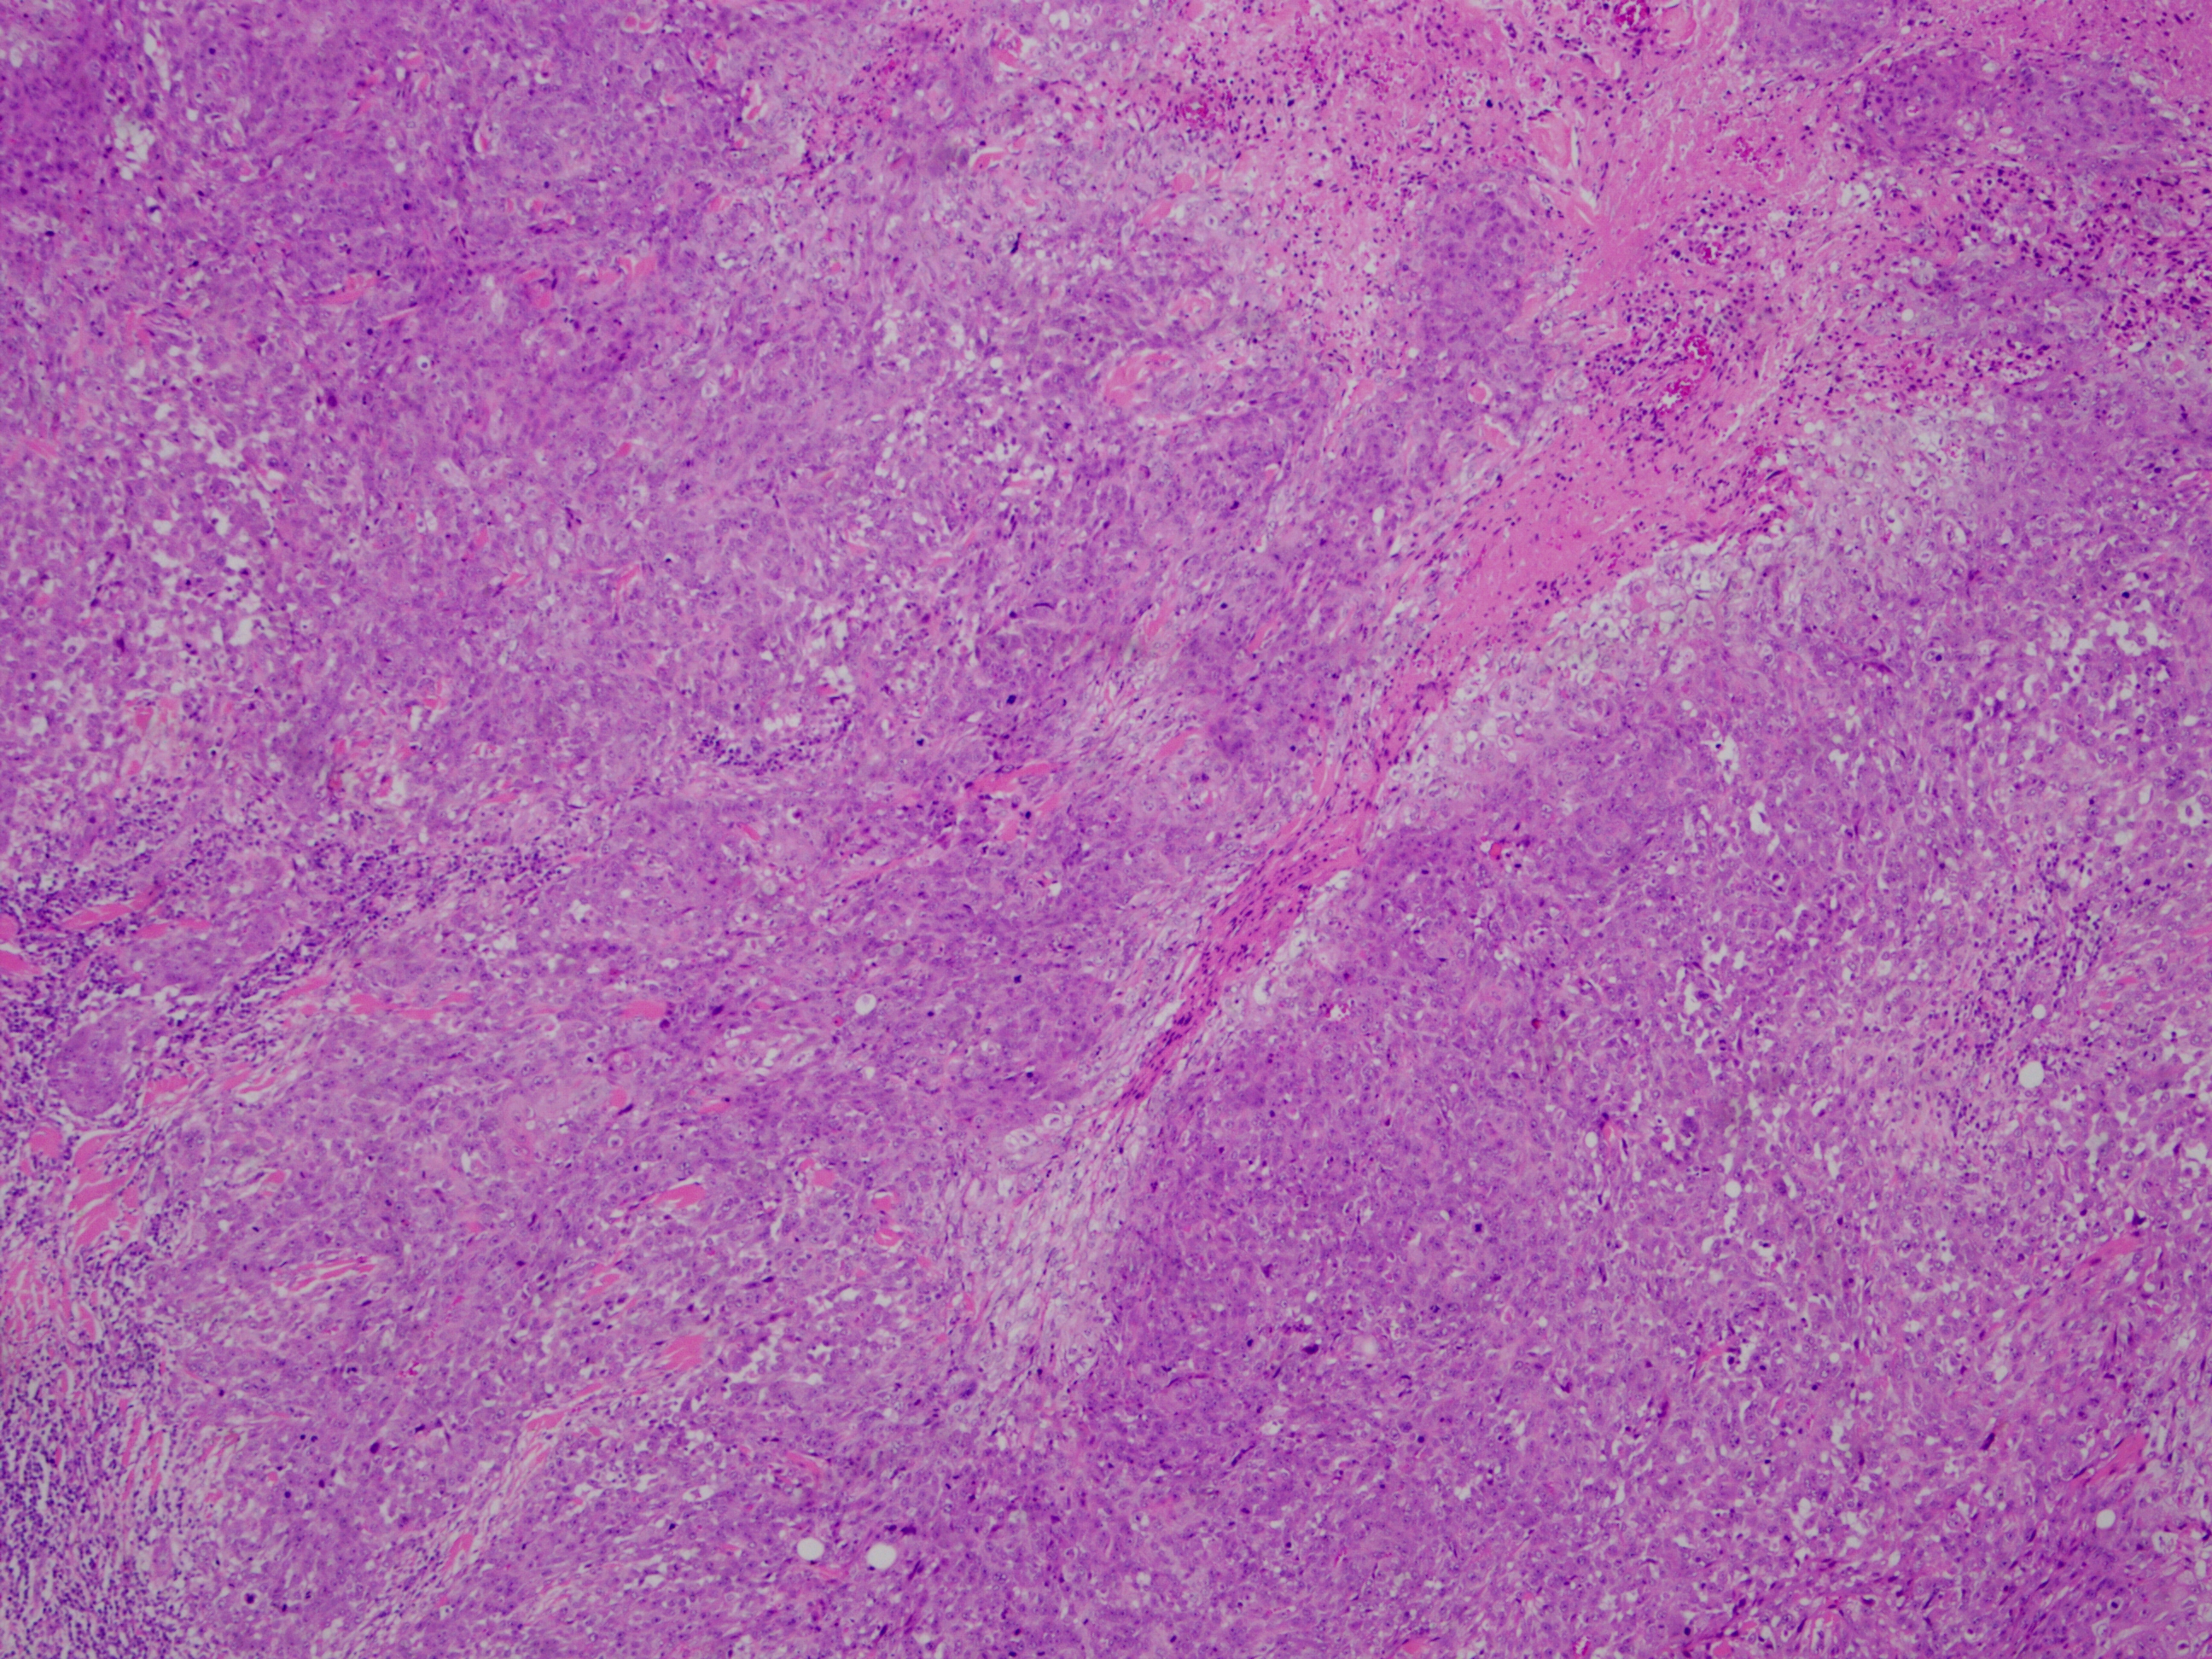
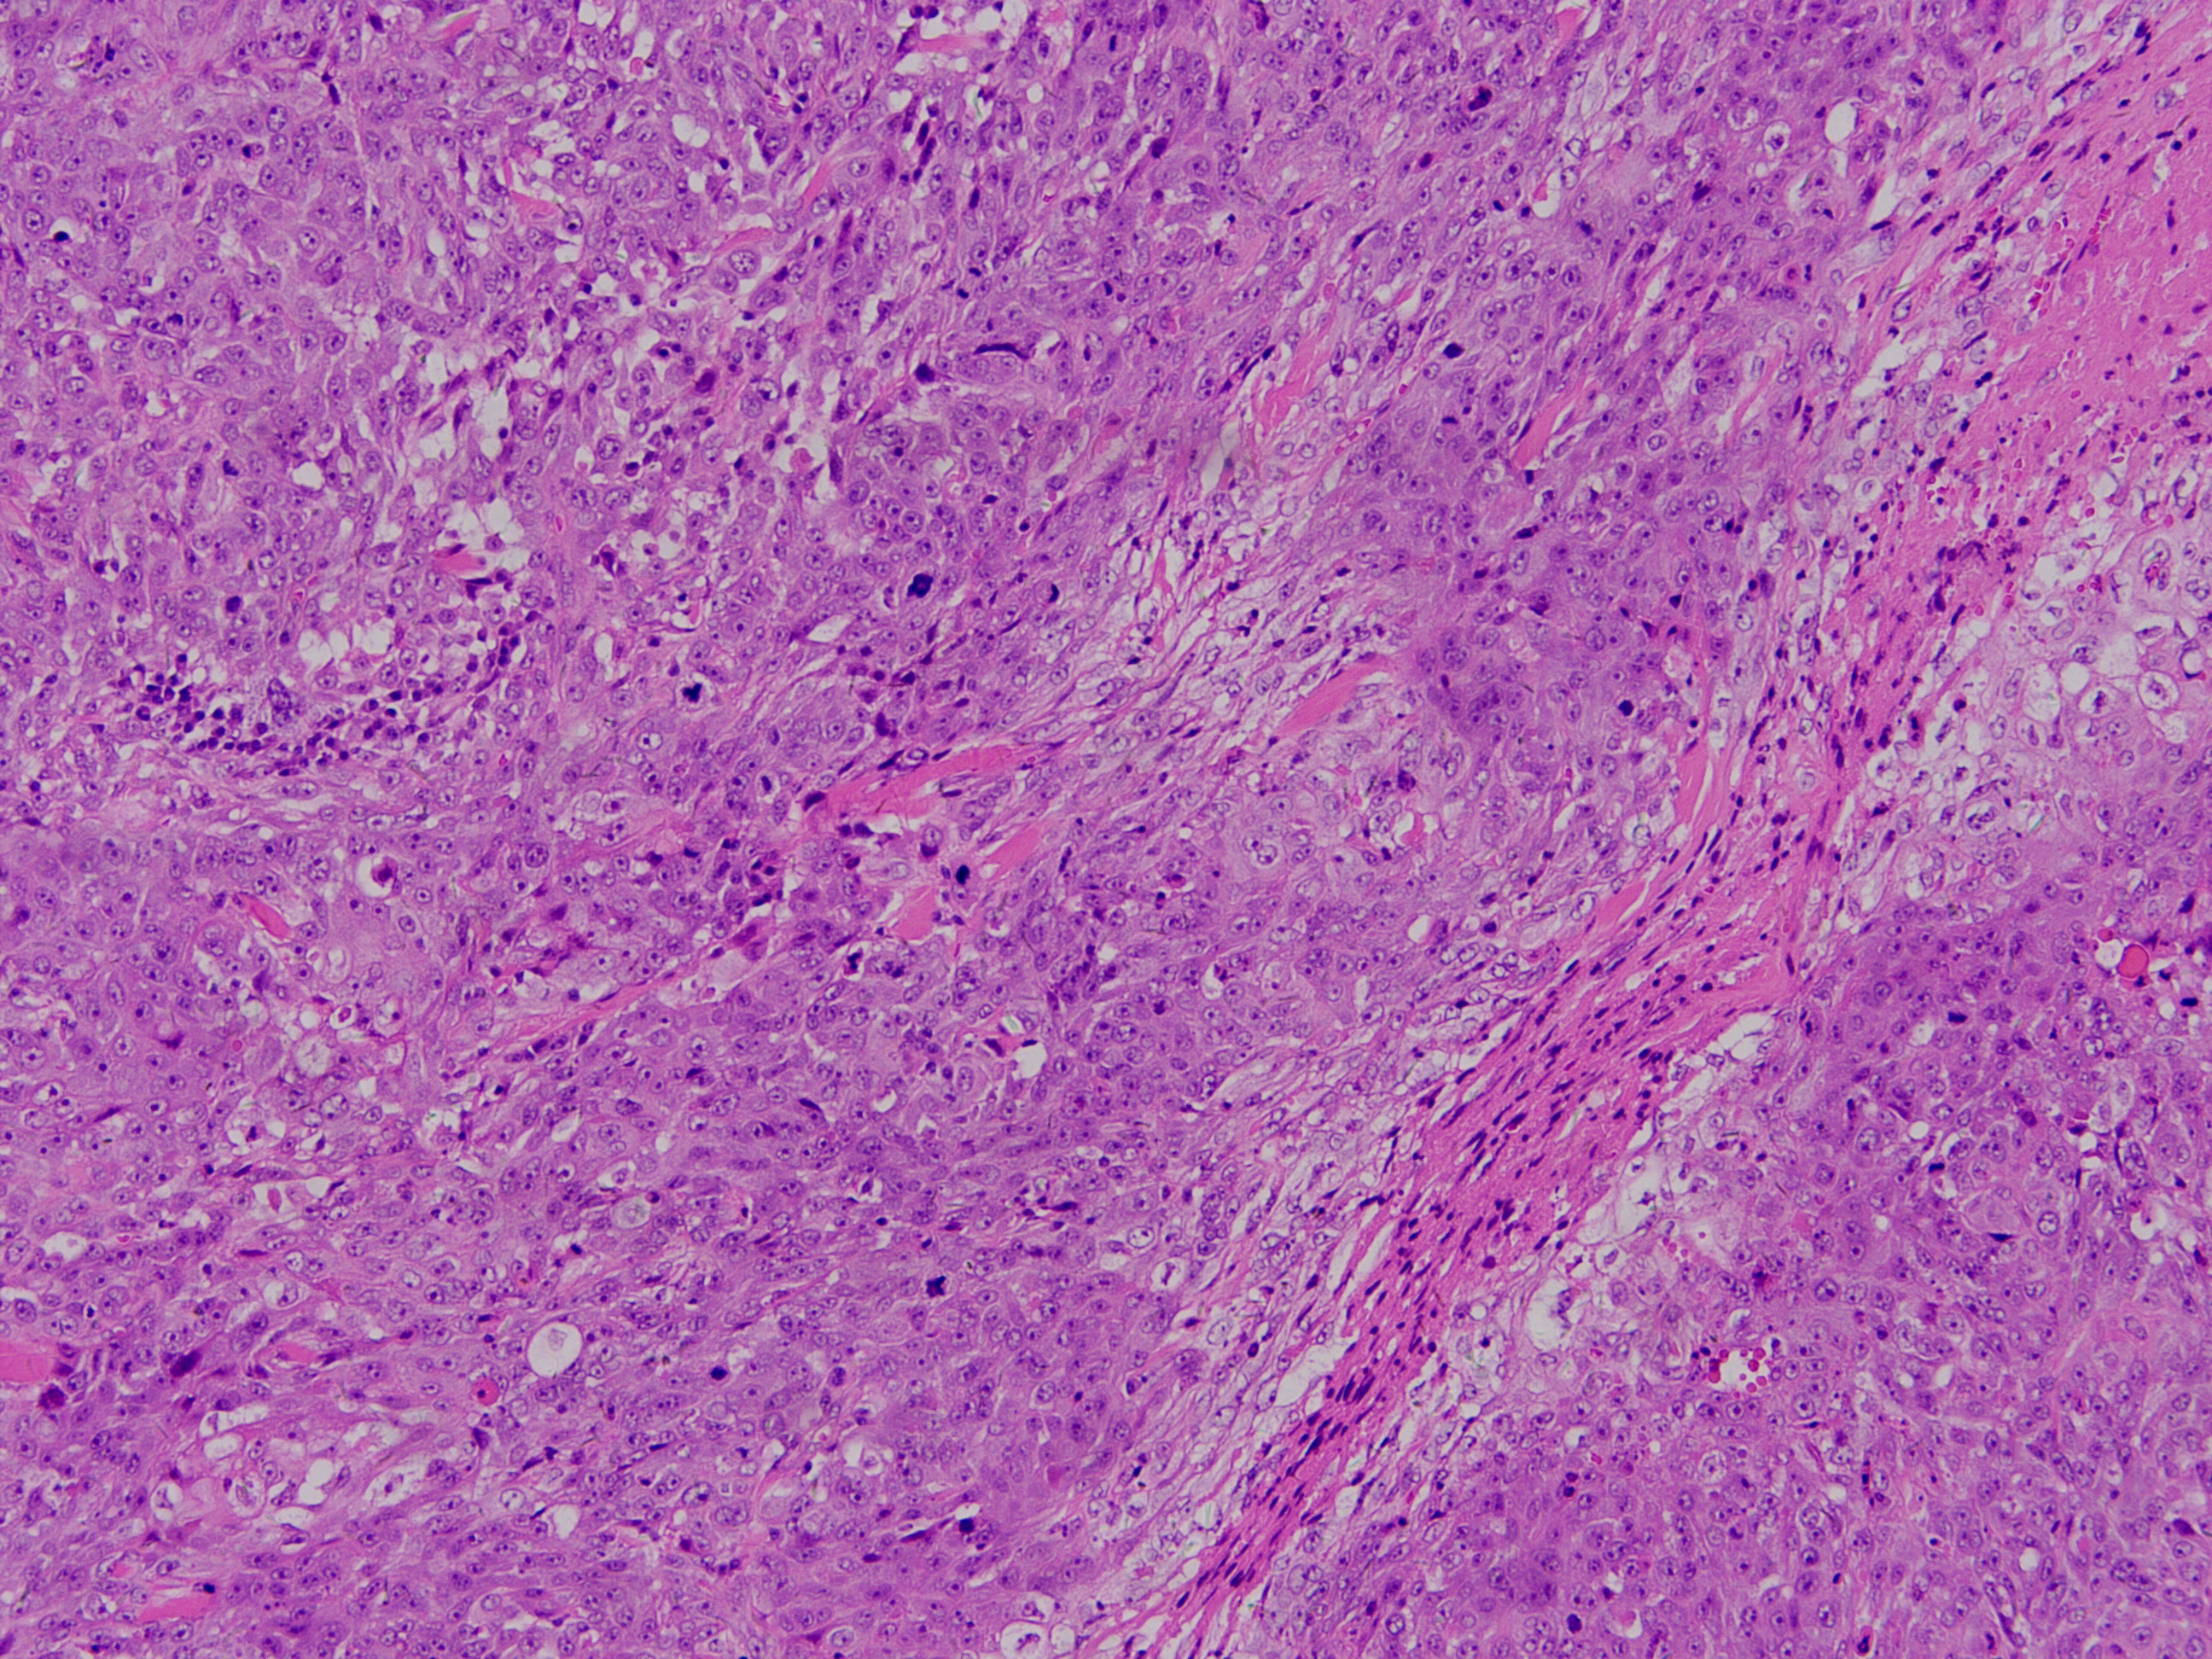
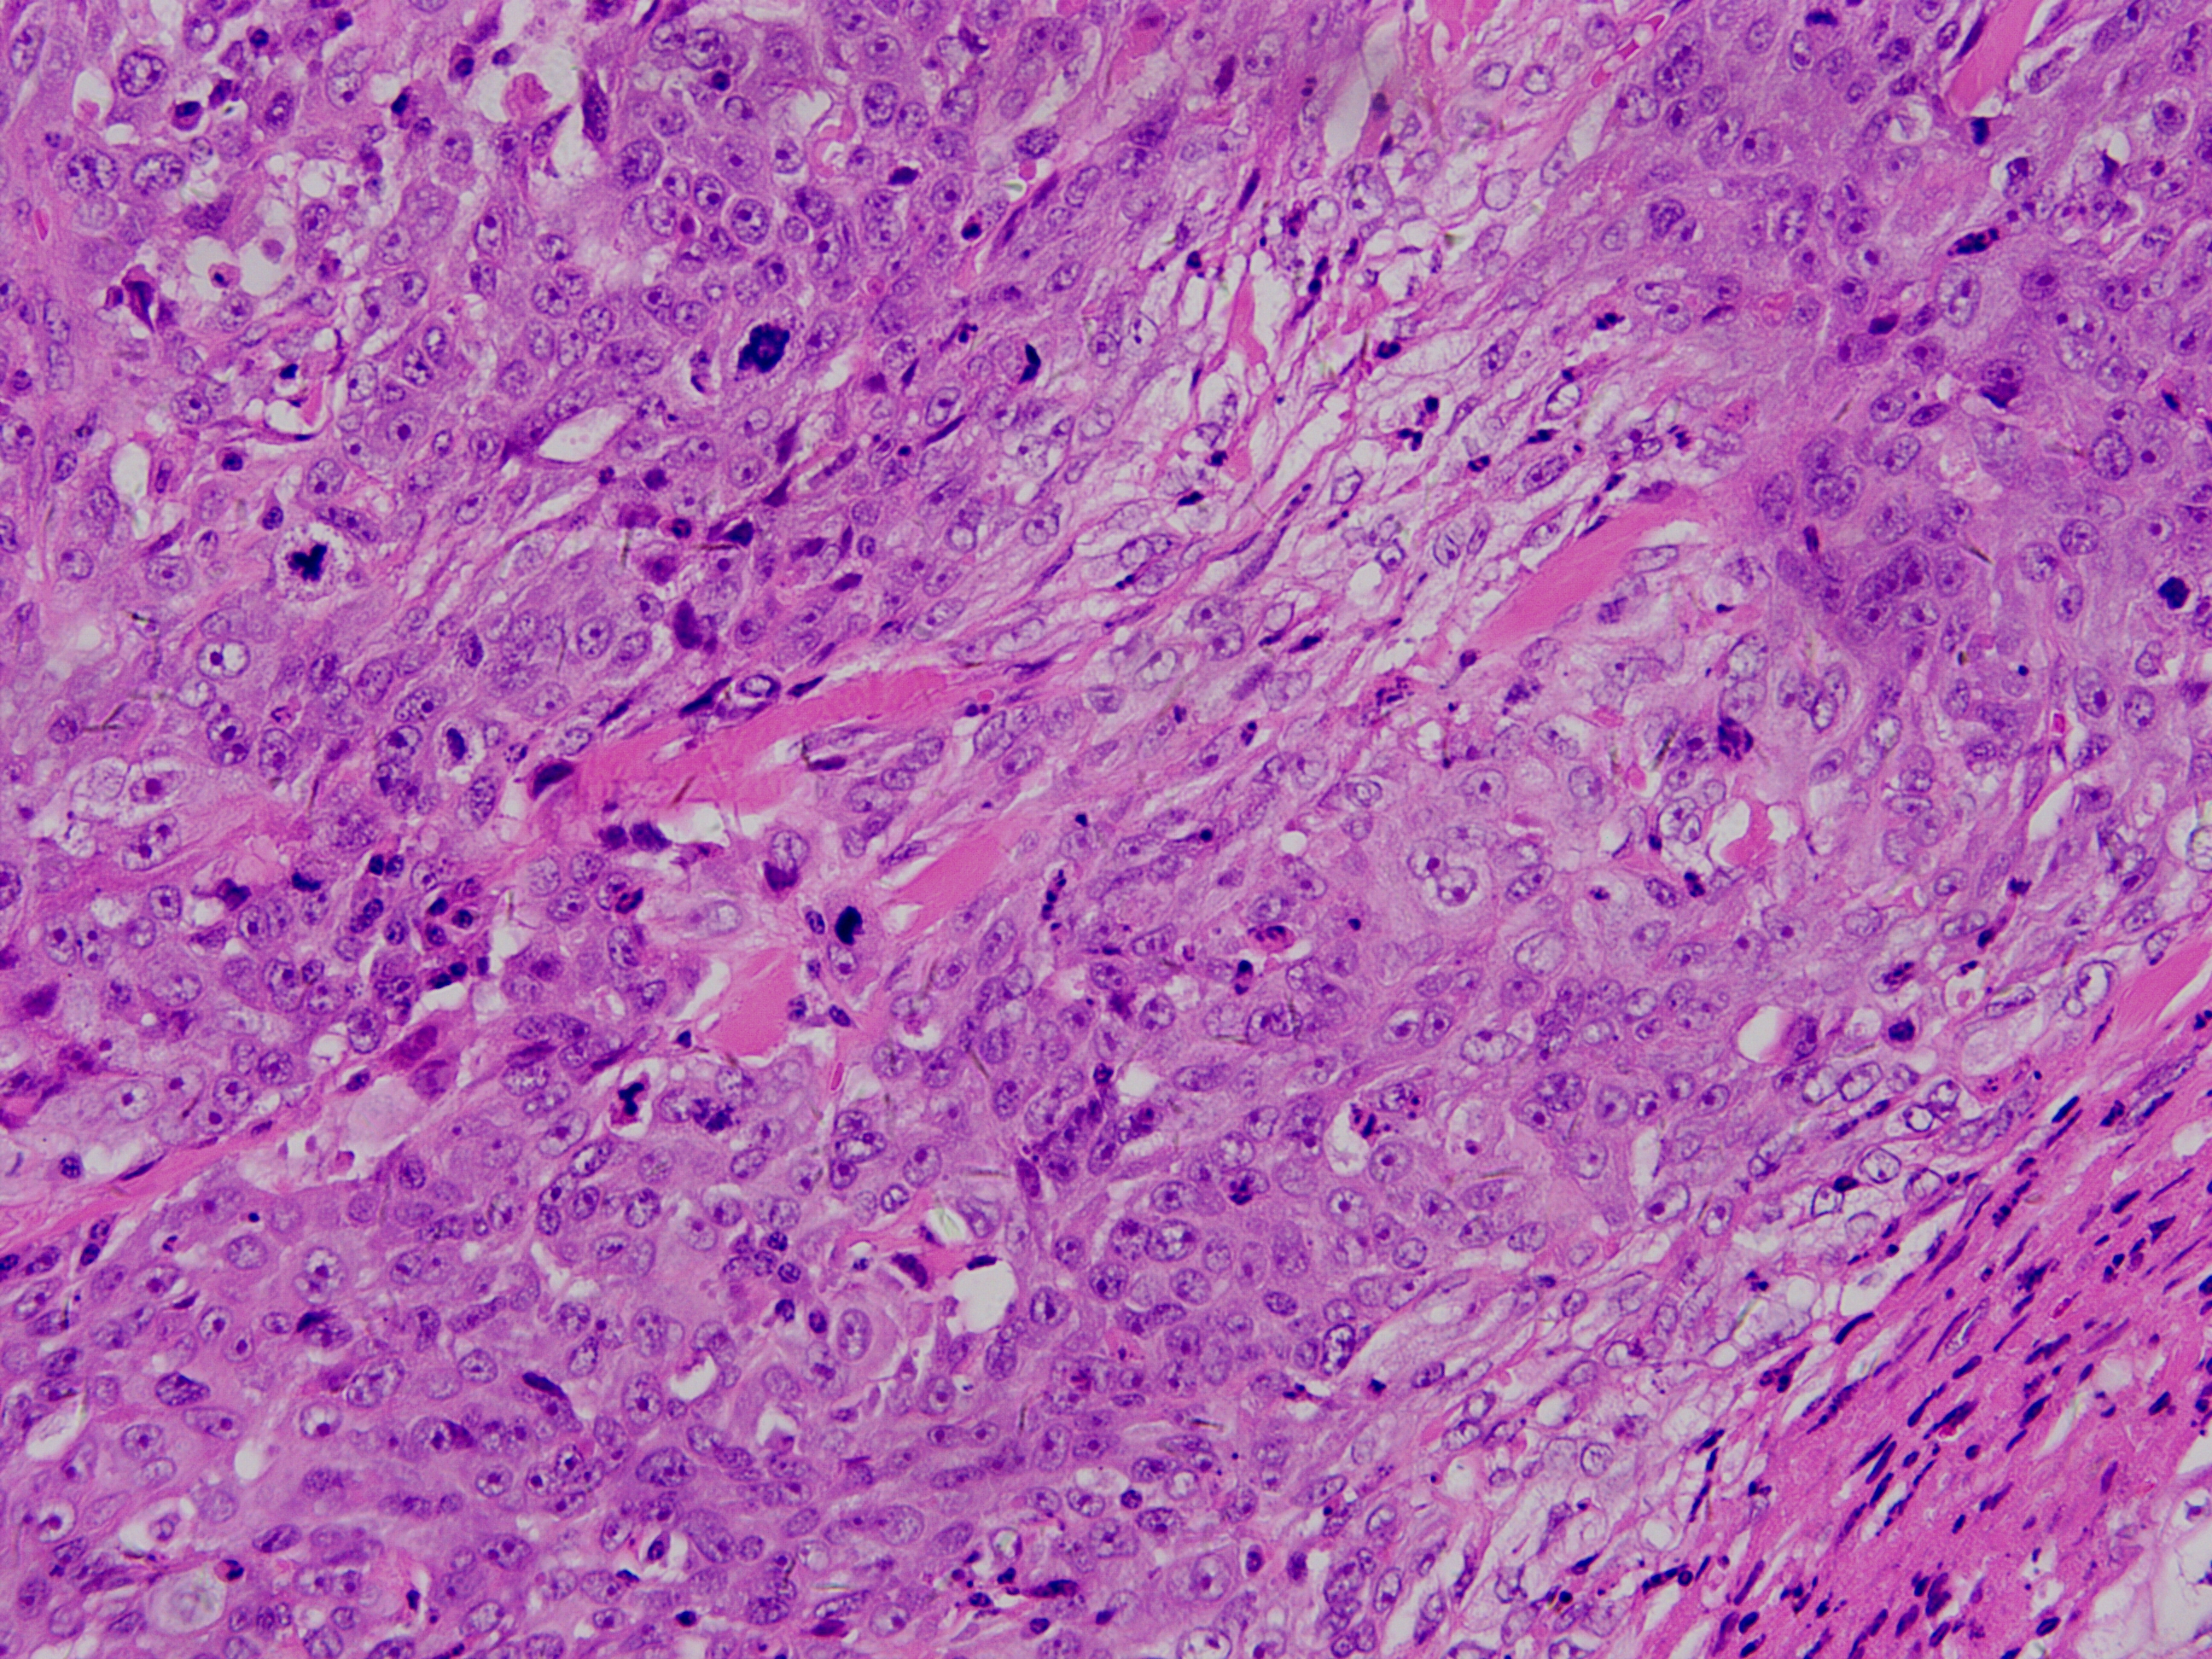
Three microscope photos at ×40, ×100 and ×200, in that order: a lesion removed from the oral cavity or oropharynx, stained with H&E, showing the tumor core.
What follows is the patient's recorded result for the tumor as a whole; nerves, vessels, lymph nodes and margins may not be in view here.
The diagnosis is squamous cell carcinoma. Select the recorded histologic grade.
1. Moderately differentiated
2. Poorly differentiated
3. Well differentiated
Poorly differentiated (option 2).
The record does not list vascular invasion, perineural invasion or metastasis to head and neck lymph nodes. The resection margin was recorded as clear of tumor.